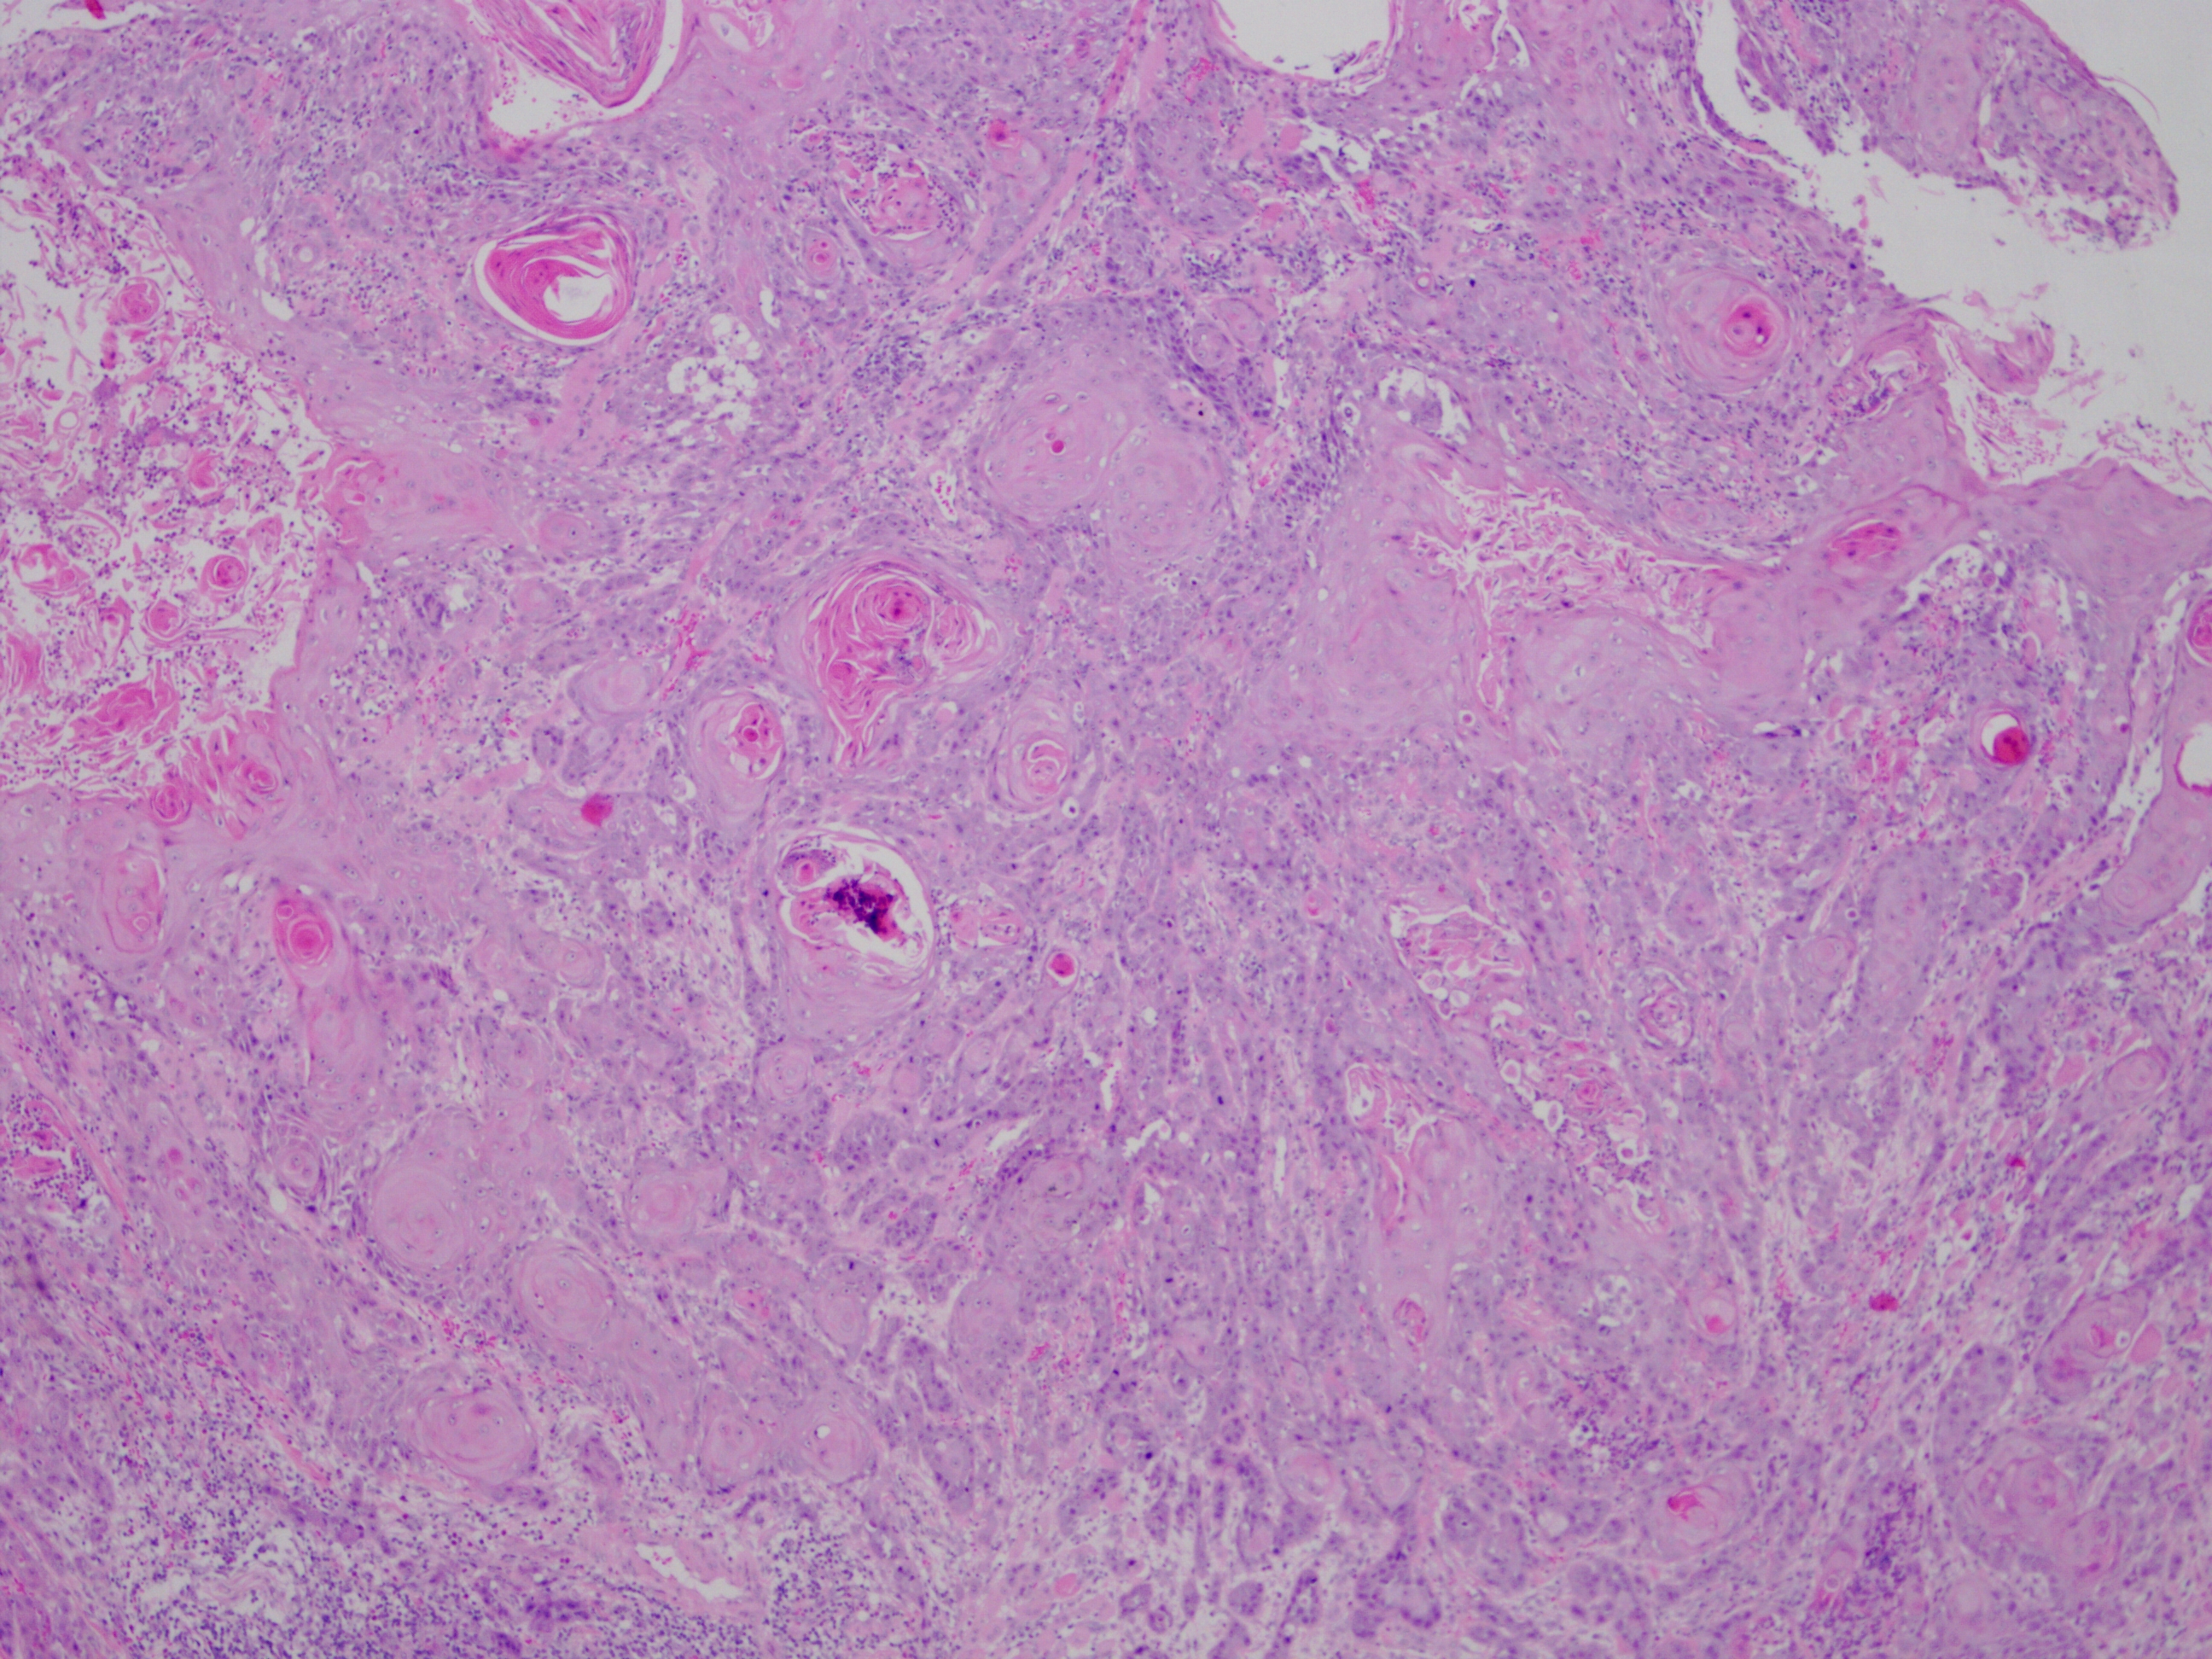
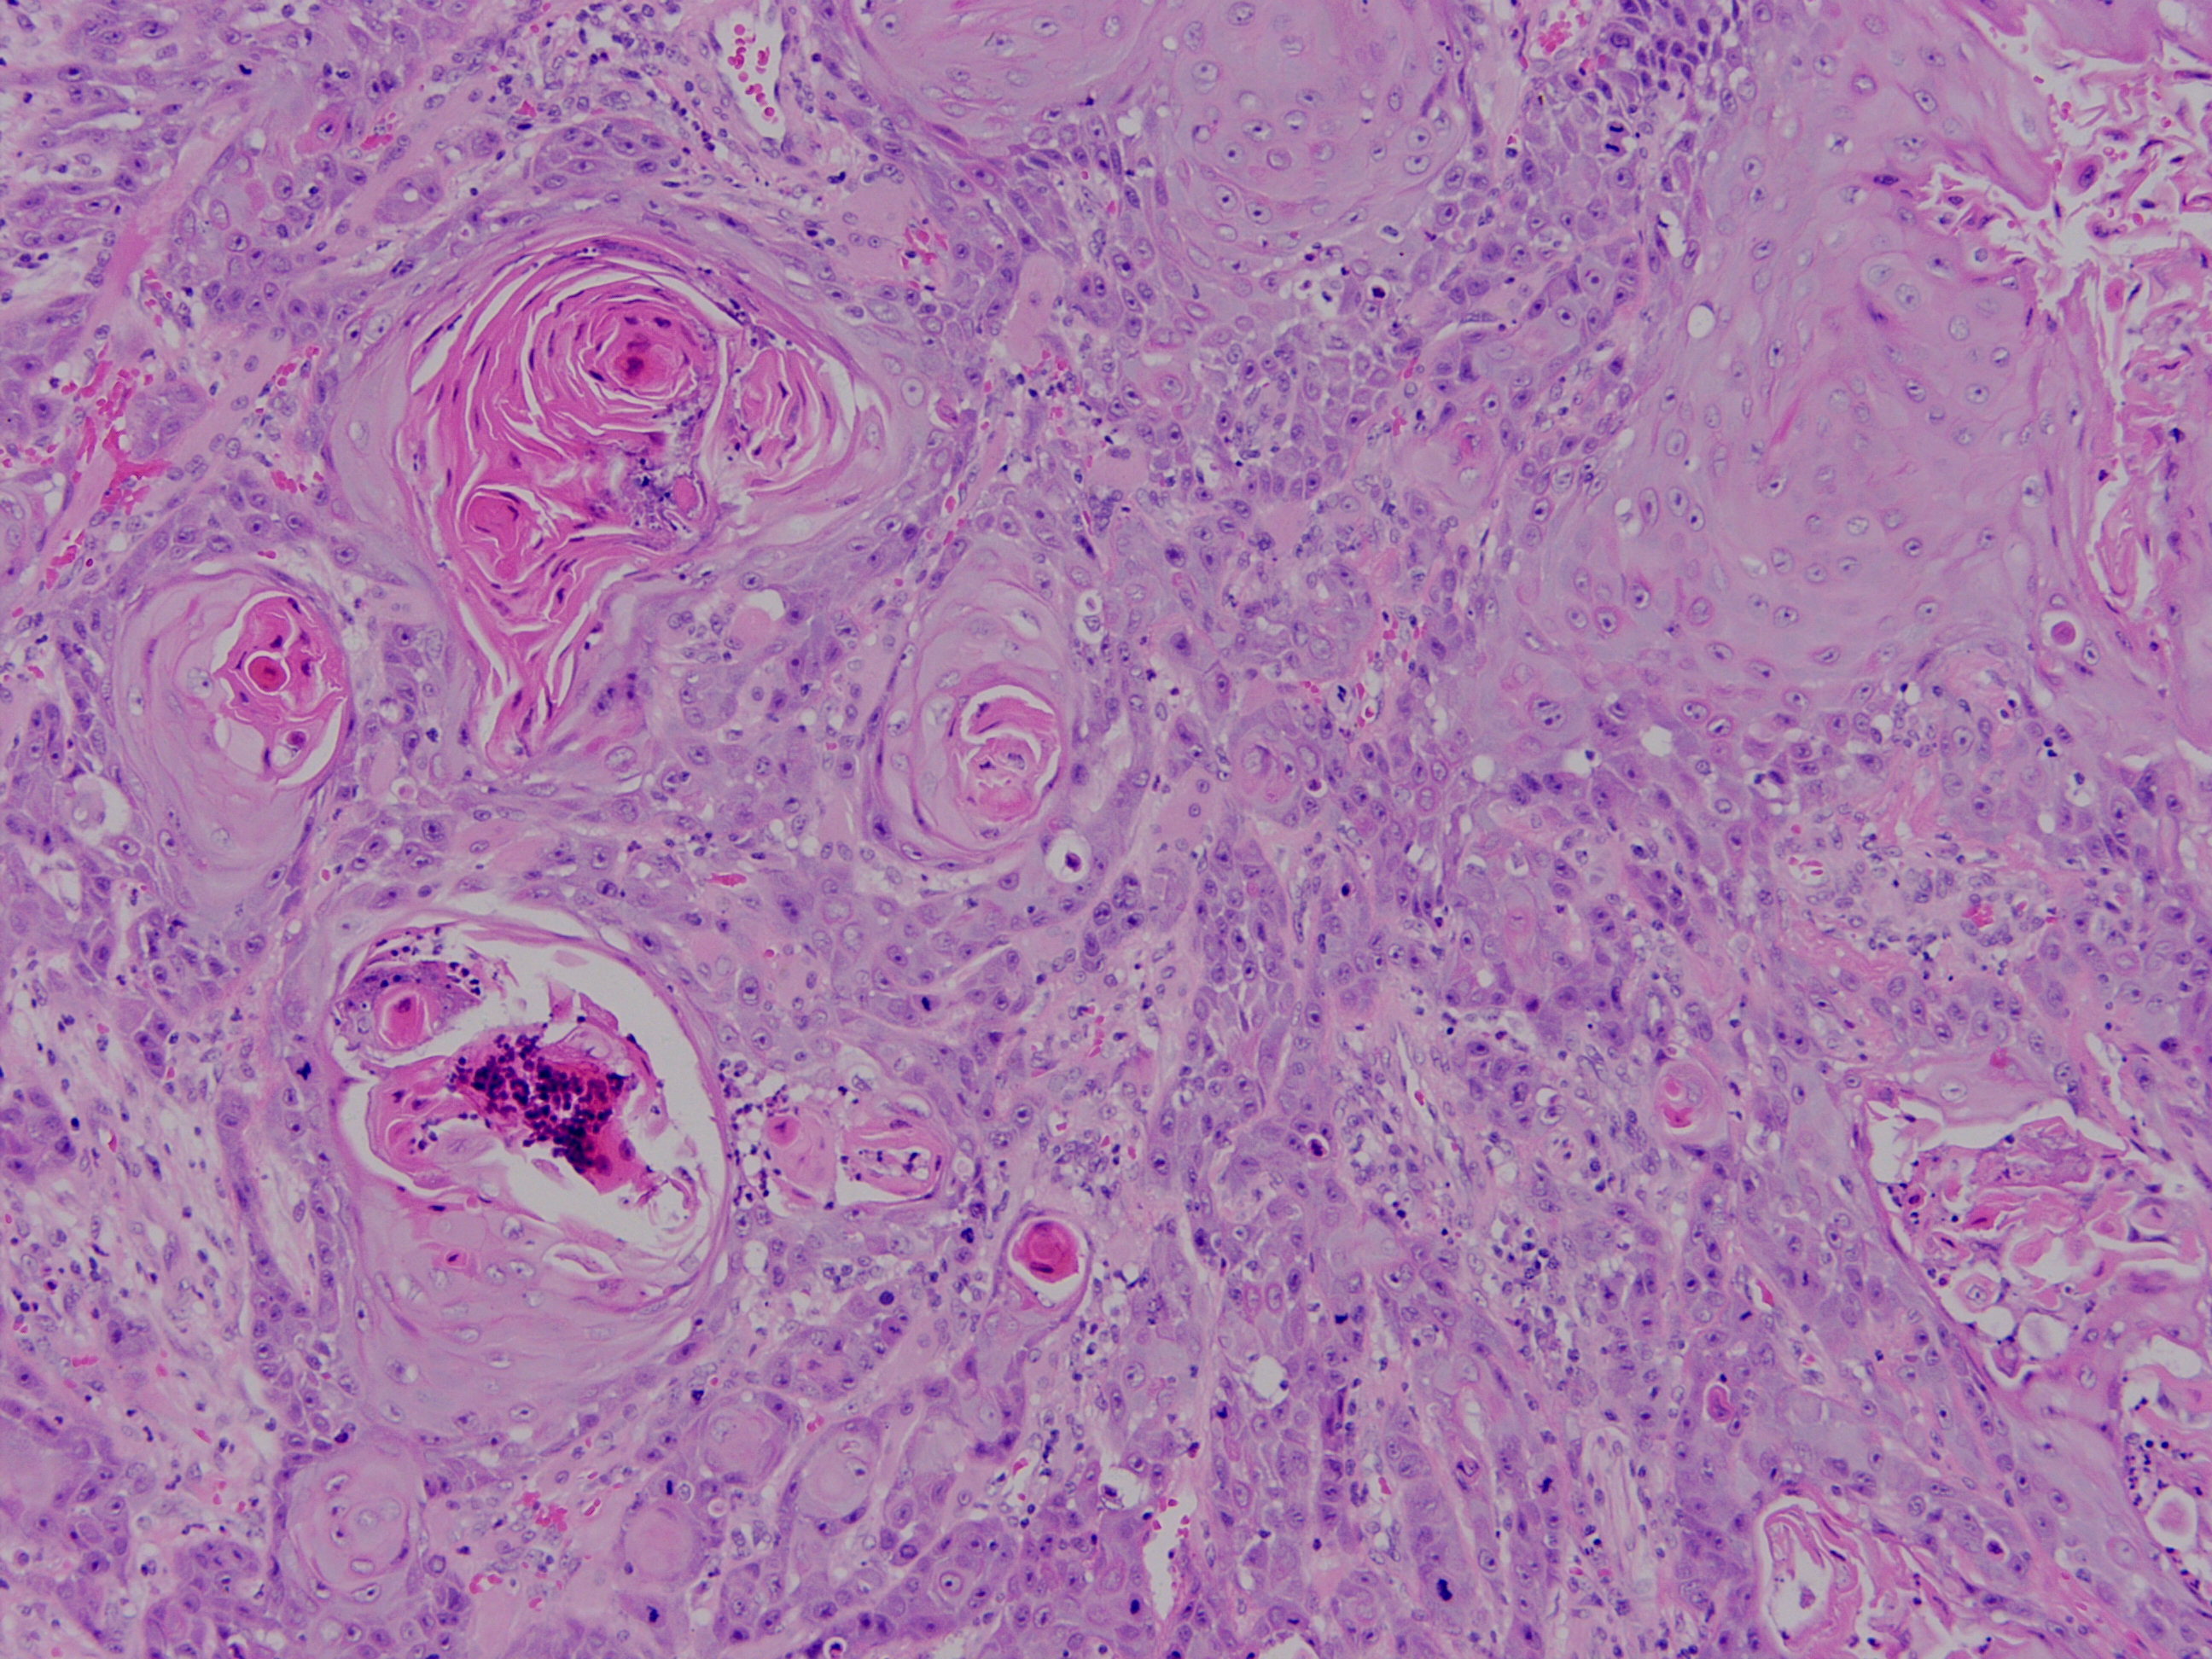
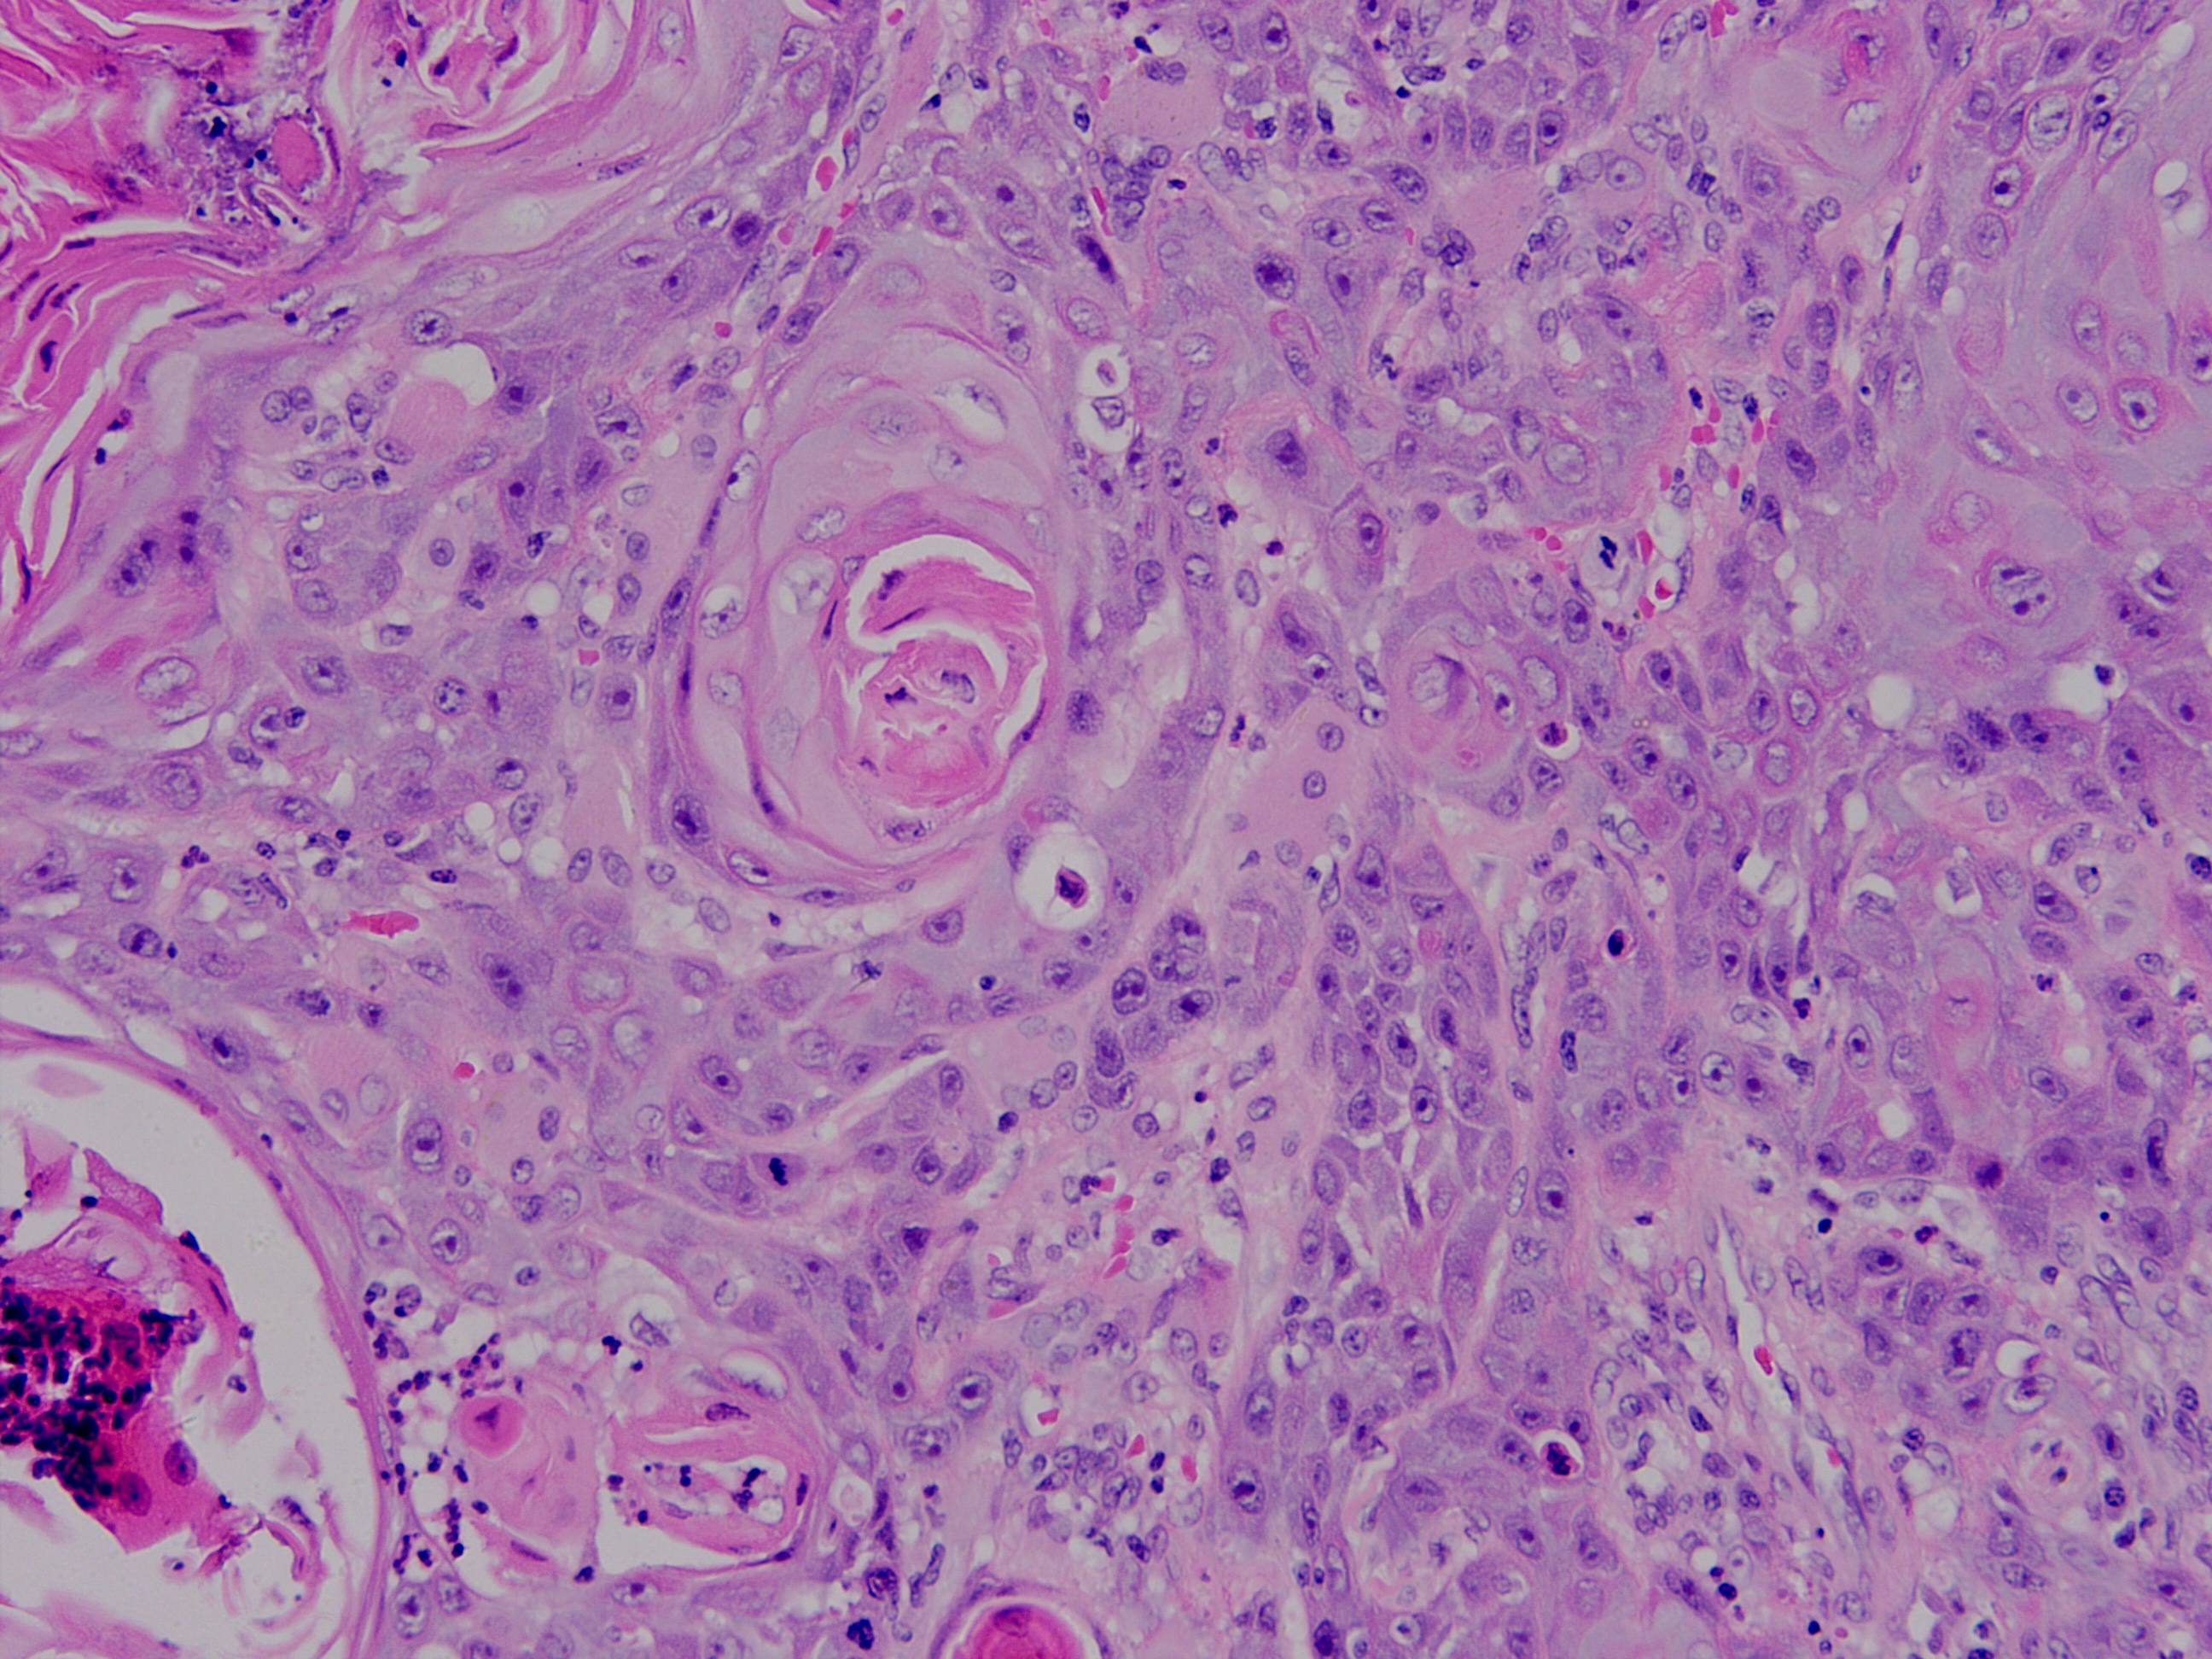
Histology of a lesion of the buccal mucosa (H&E). The pathologist photographed the central part of the tumor using 4x, 10x and 20x objectives, in that order.
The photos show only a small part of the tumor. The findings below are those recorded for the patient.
Diagnosis: oral squamous cell carcinoma
Histologic grade: moderately differentiated
Perineural invasion: recorded
Vascular invasion: not recorded
Metastasis to head and neck lymph nodes: recorded
Resection margin: clear of tumor